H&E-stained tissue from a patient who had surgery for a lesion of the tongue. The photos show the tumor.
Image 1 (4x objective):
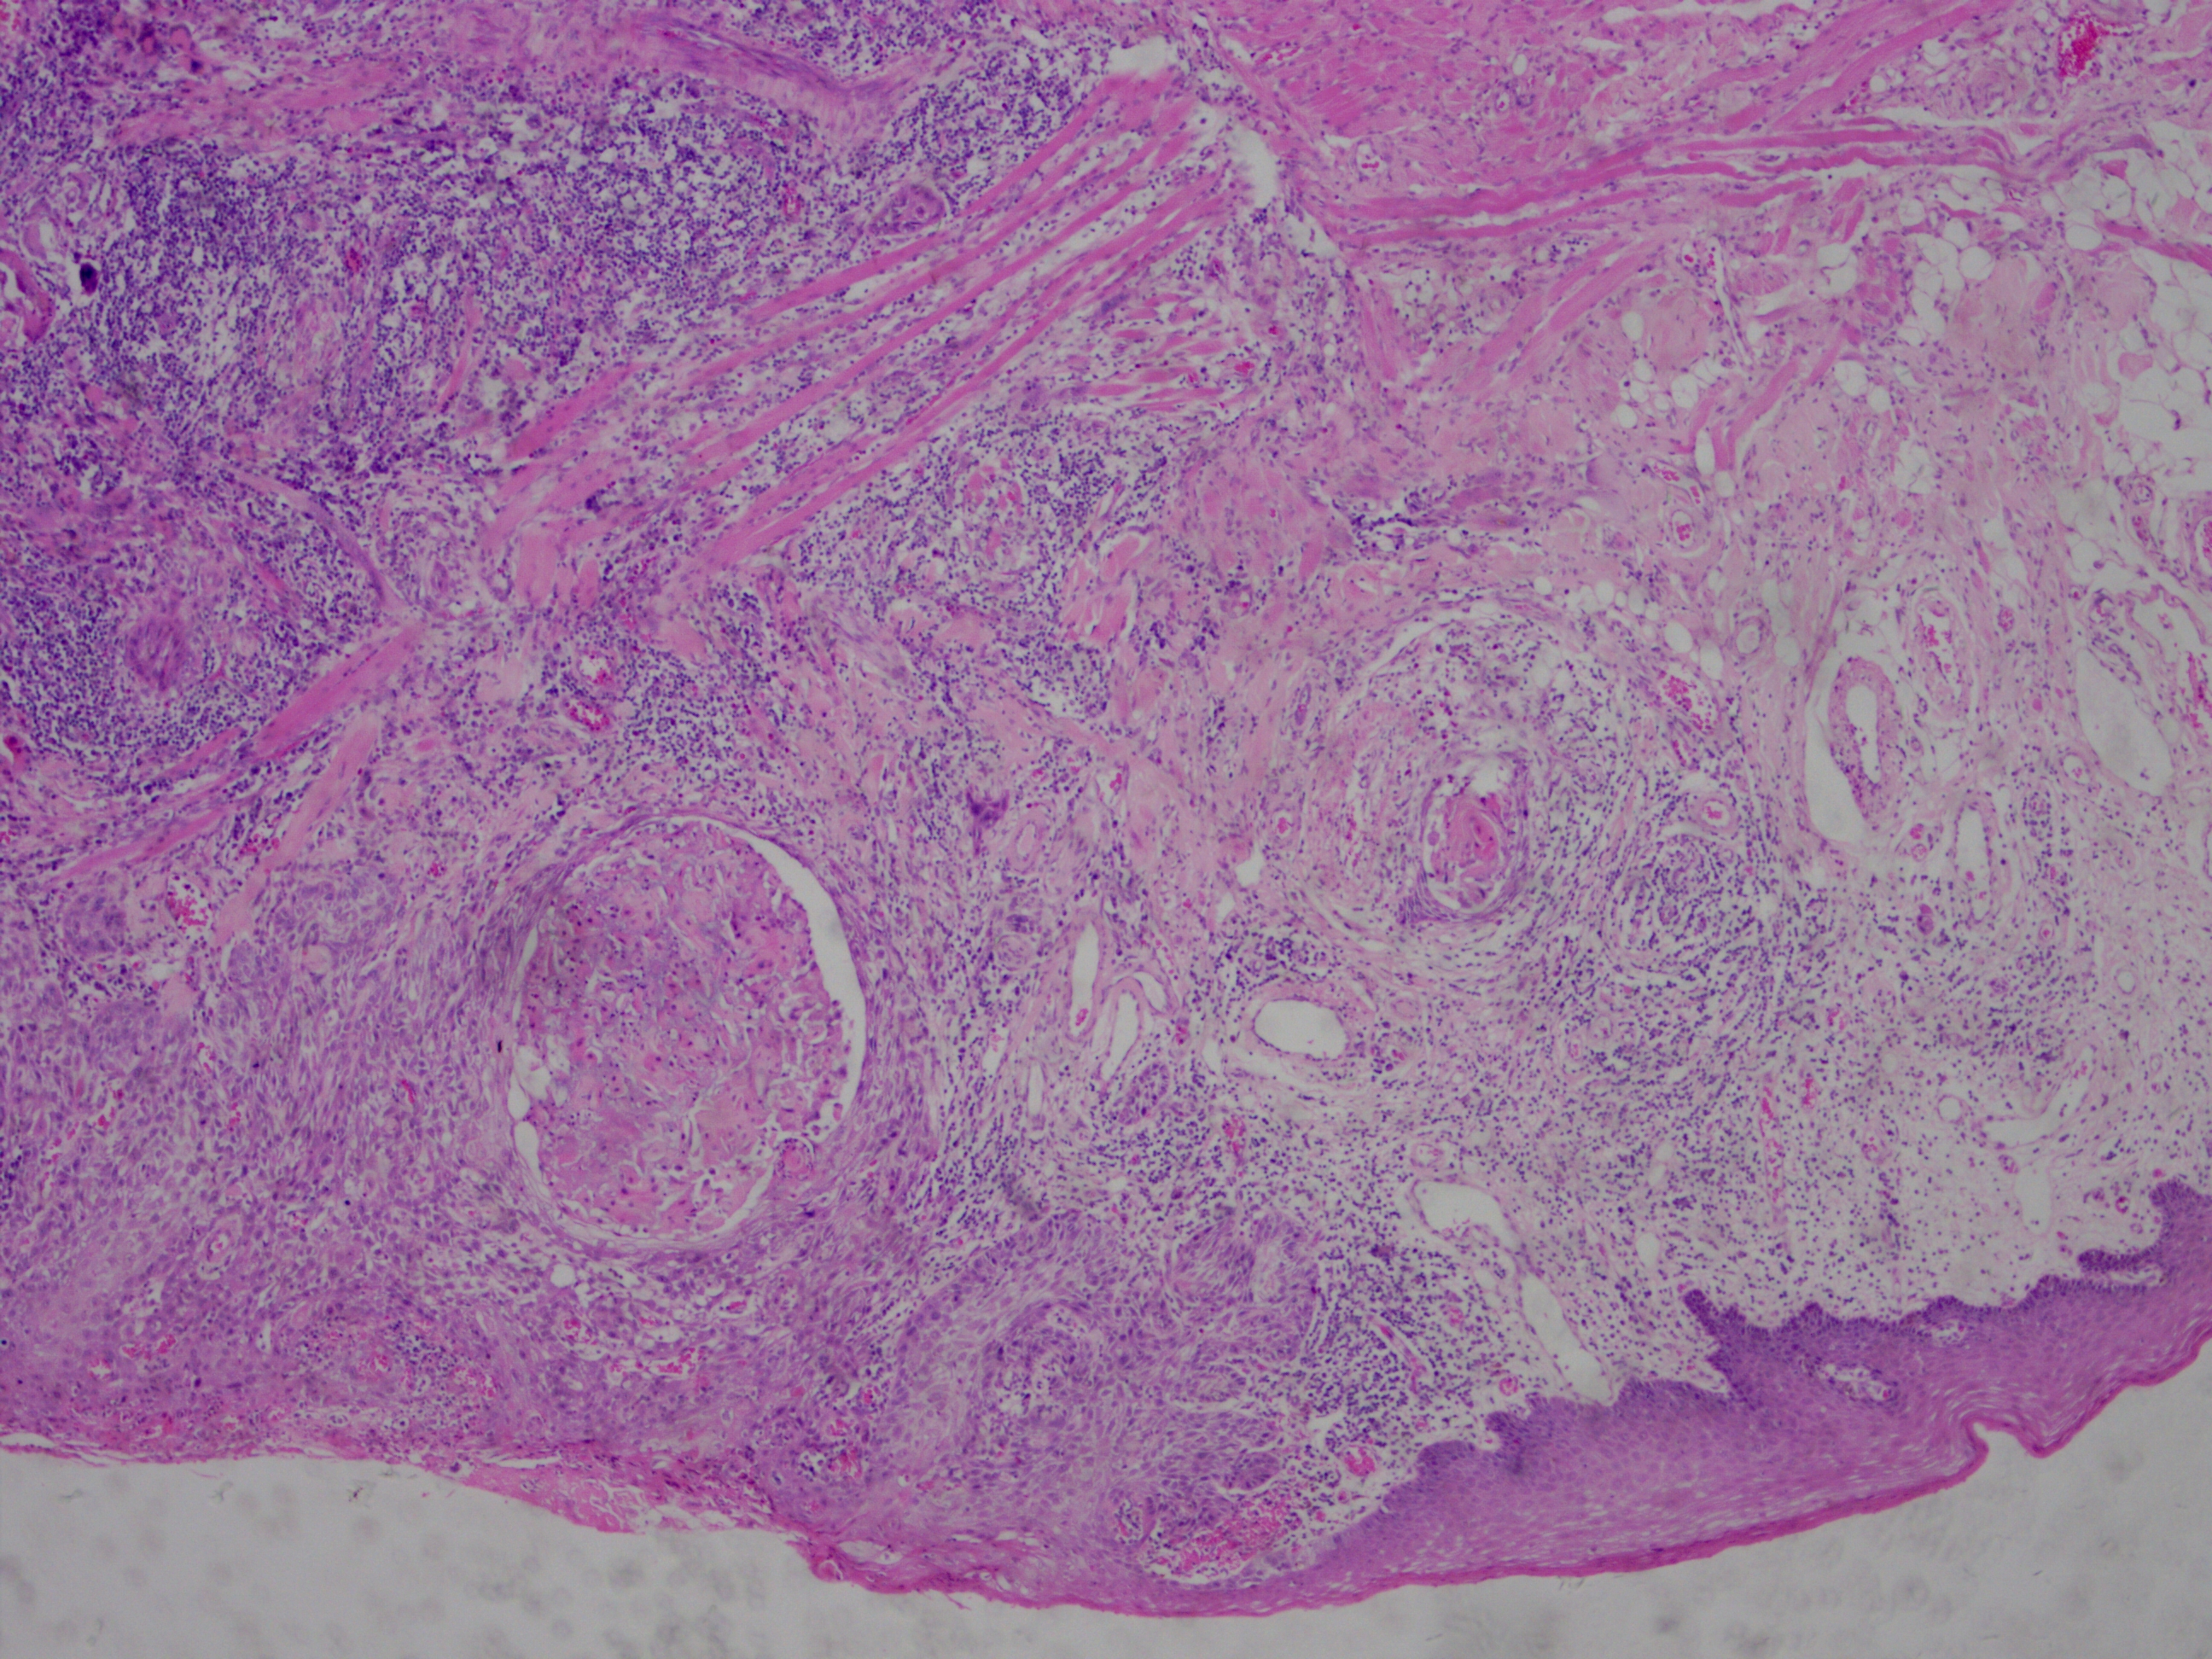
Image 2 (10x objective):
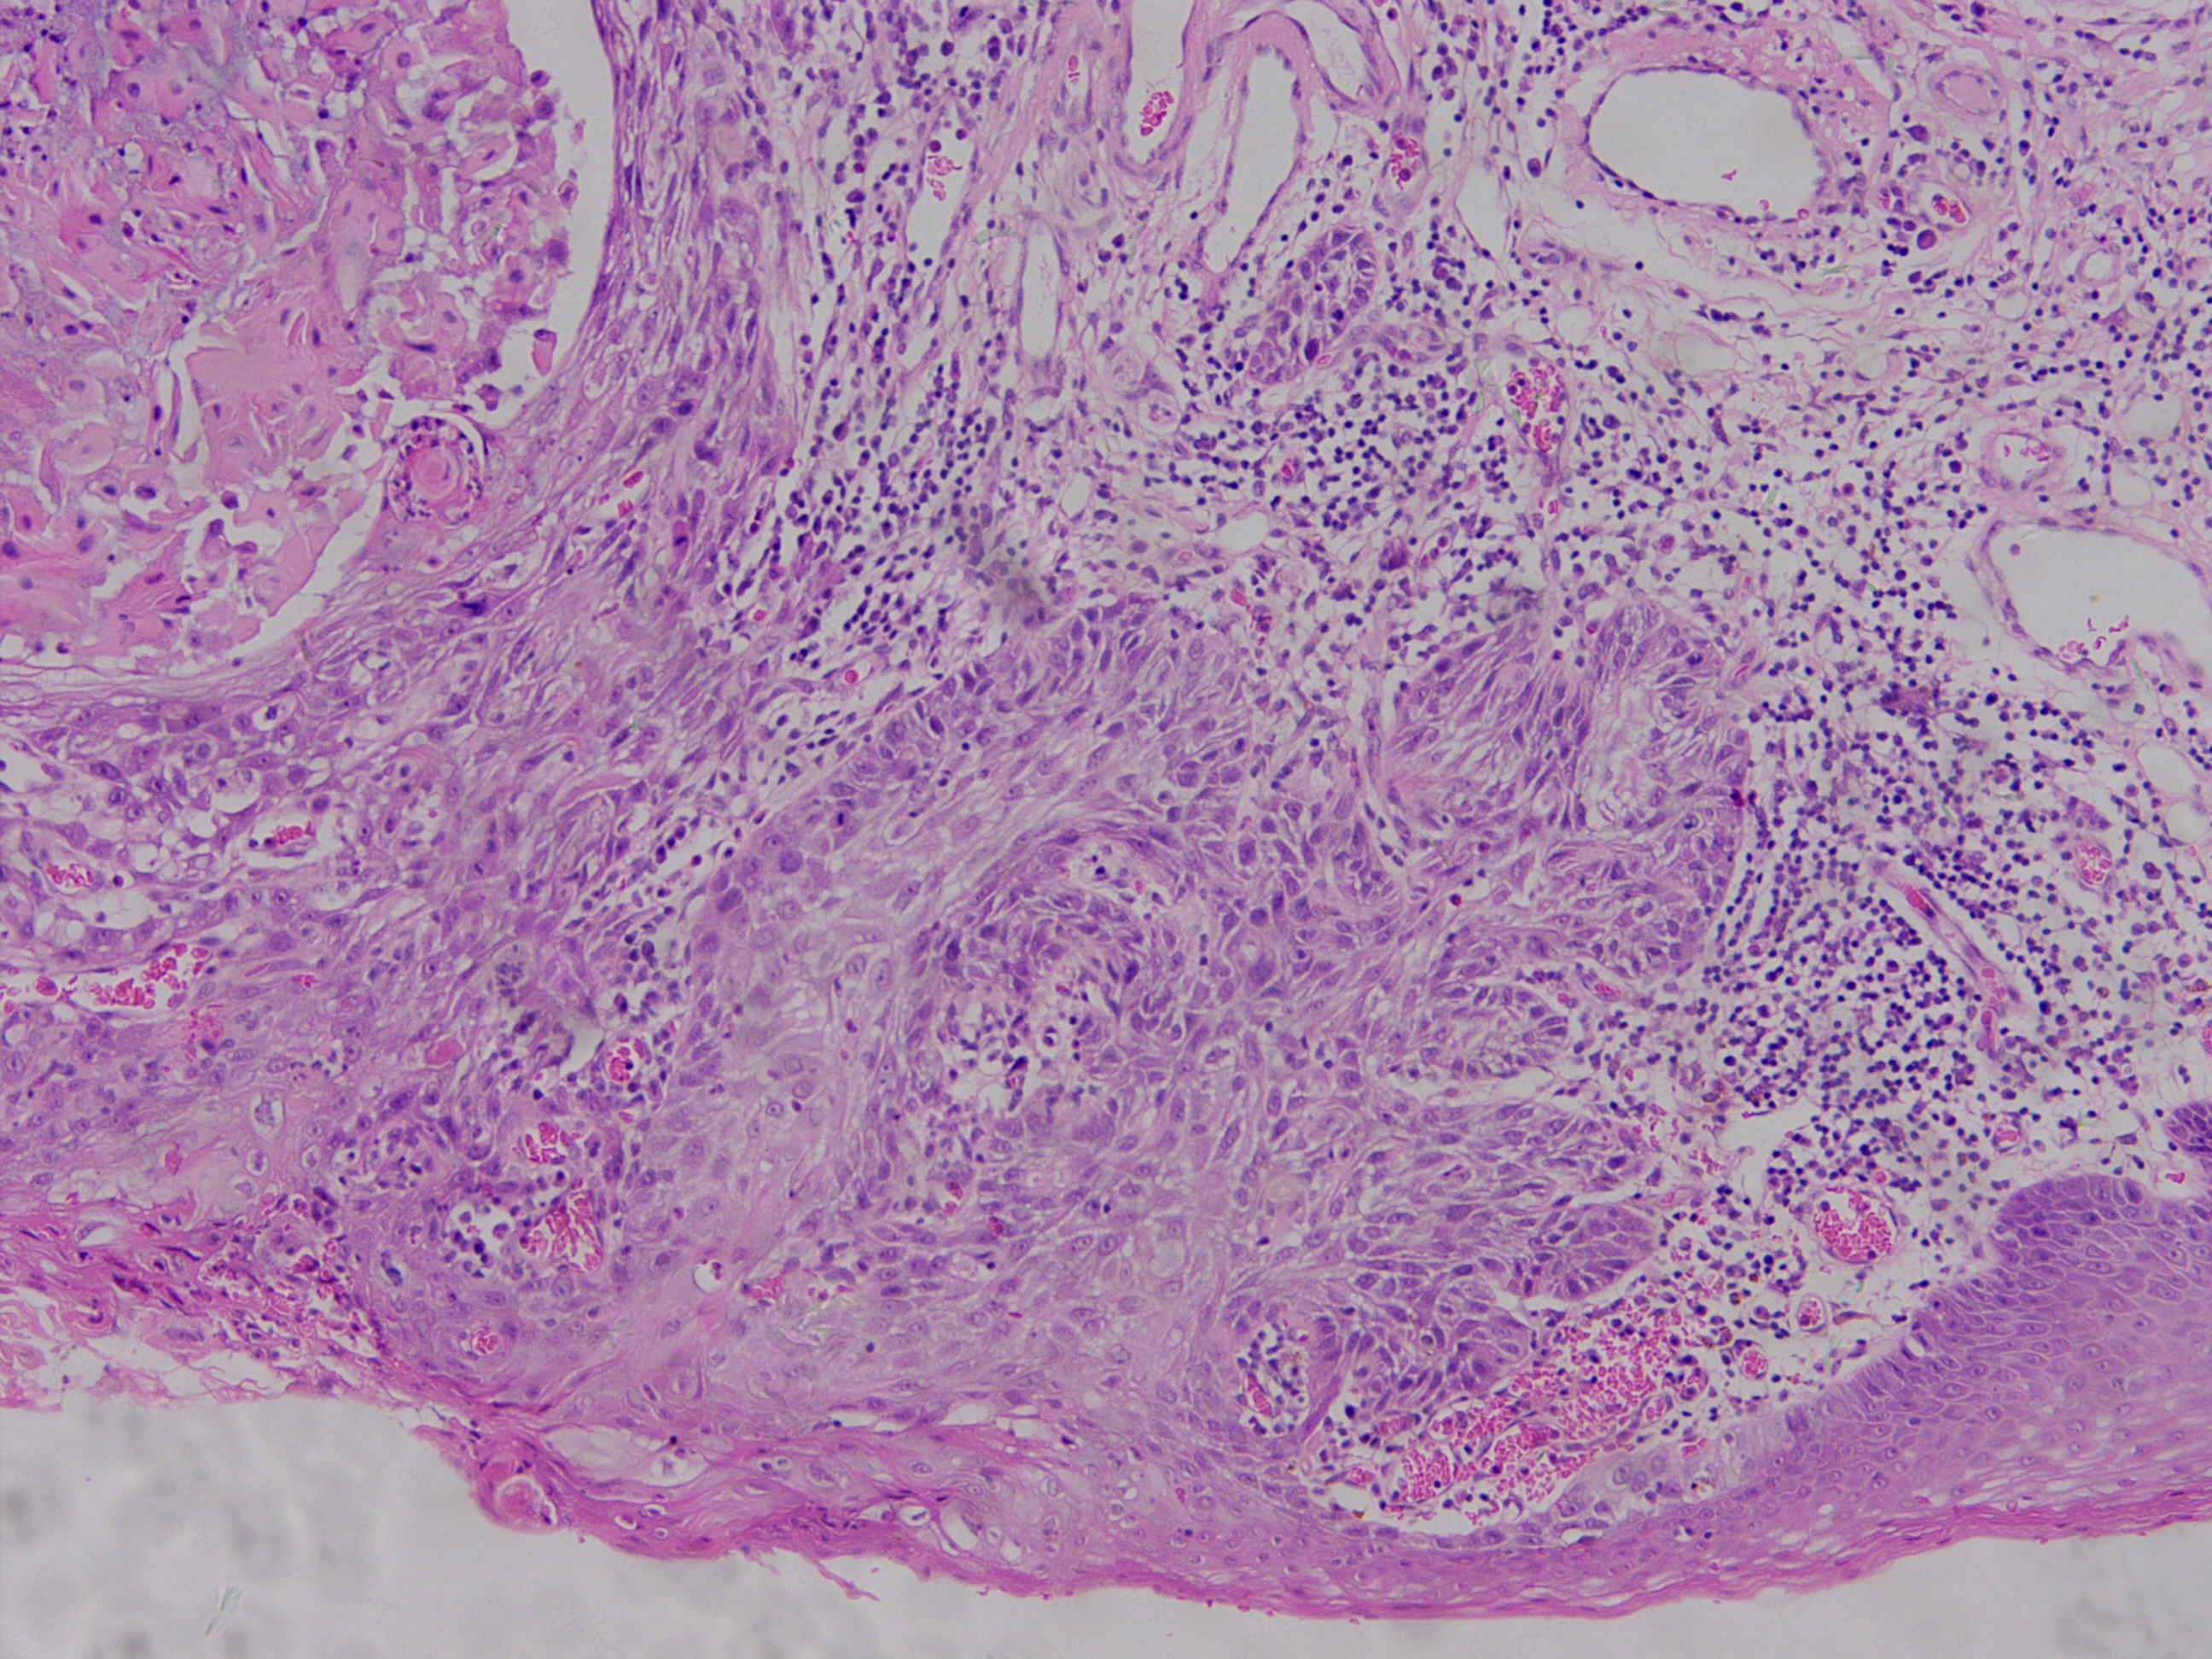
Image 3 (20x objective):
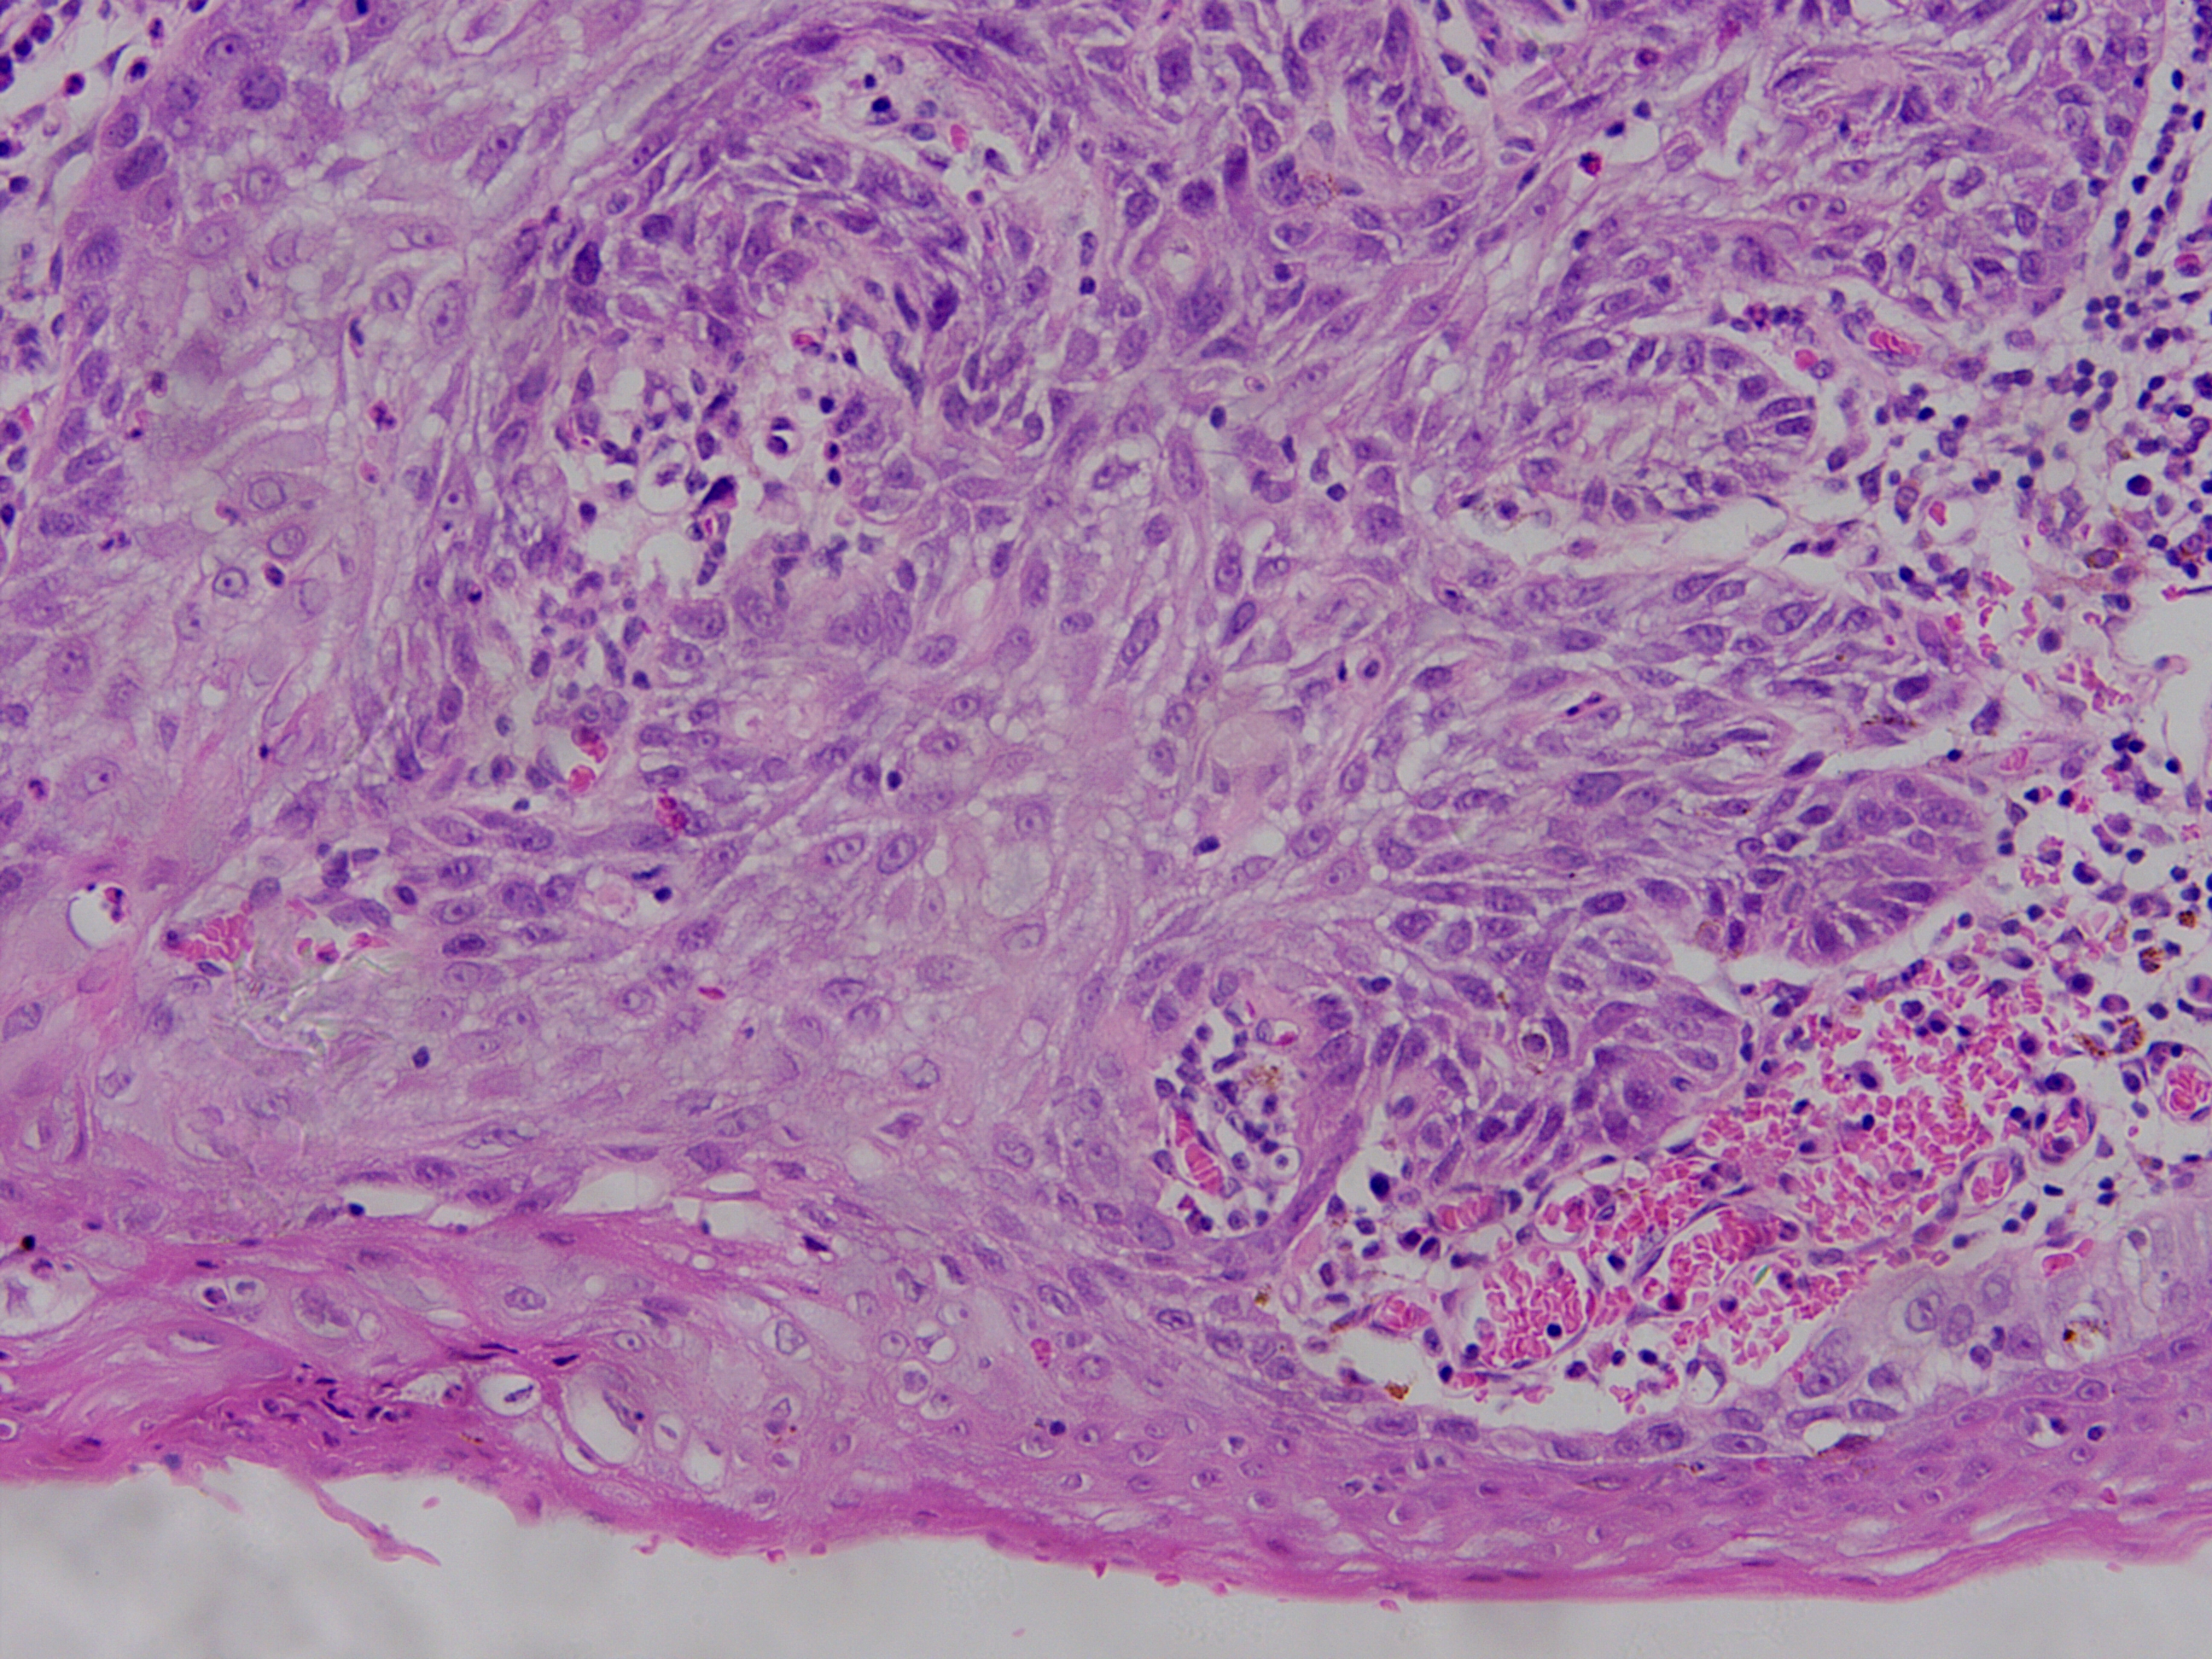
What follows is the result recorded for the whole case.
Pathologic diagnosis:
Well differentiated oral squamous cell carcinoma.